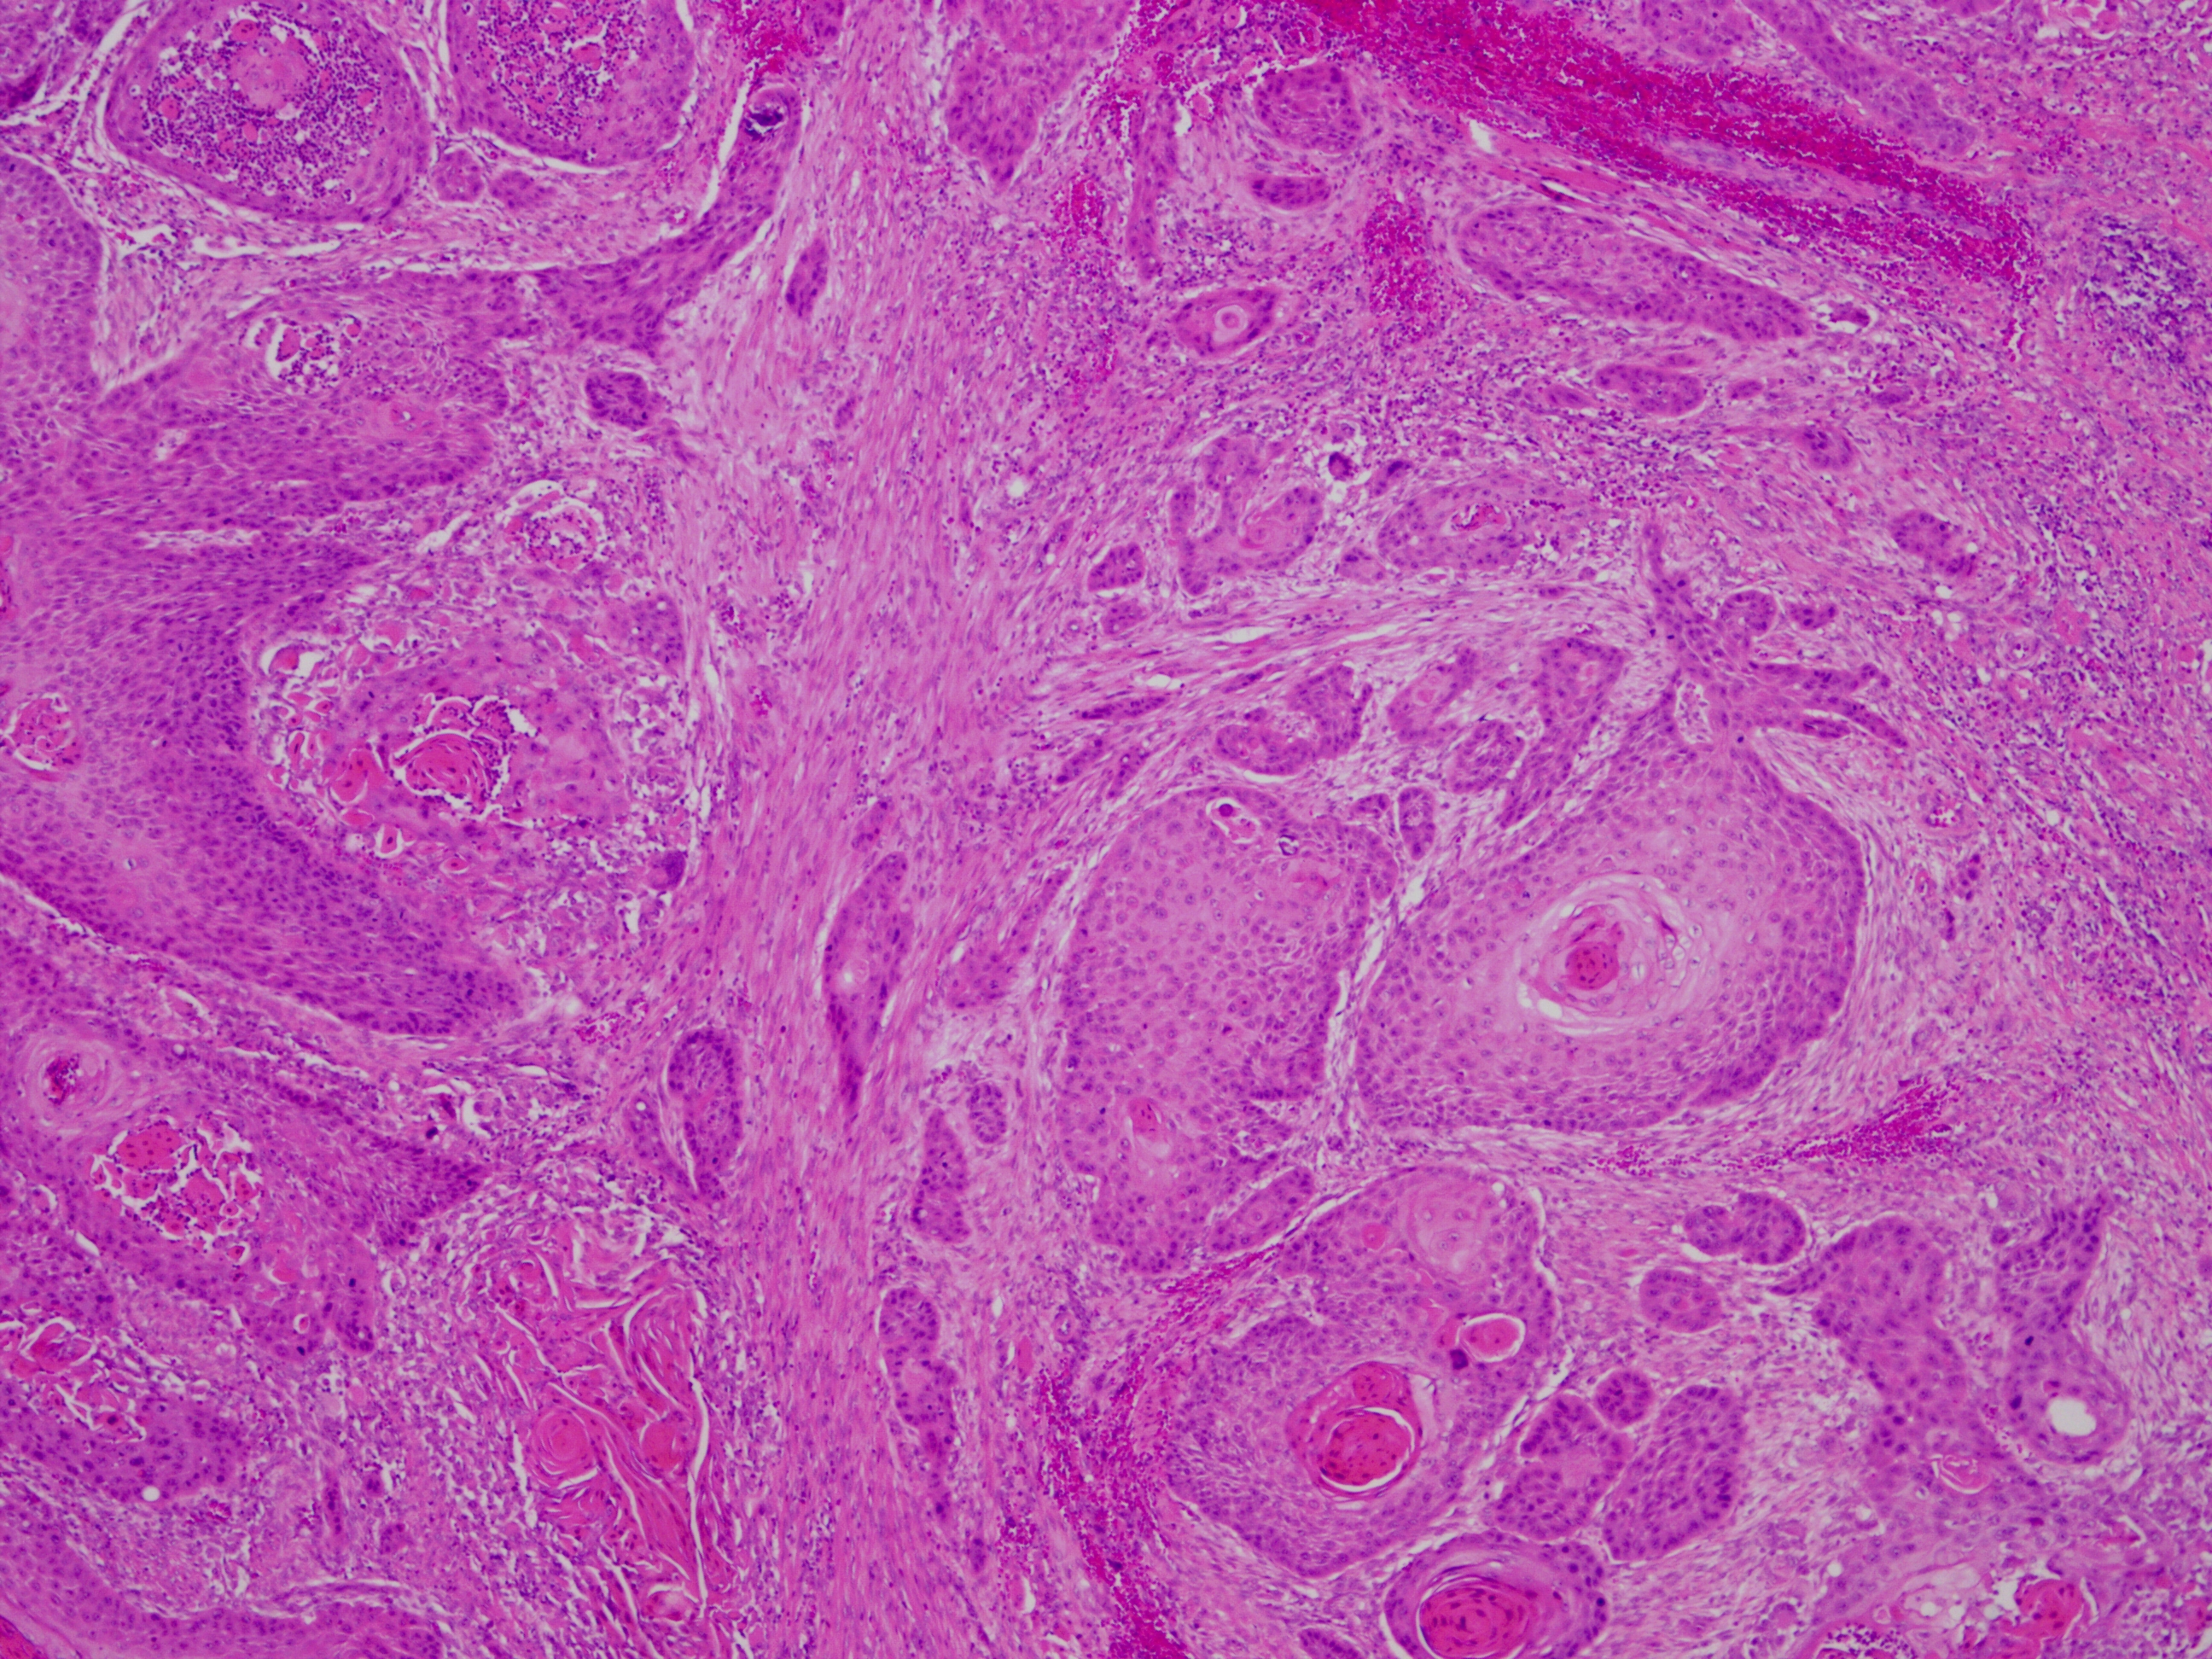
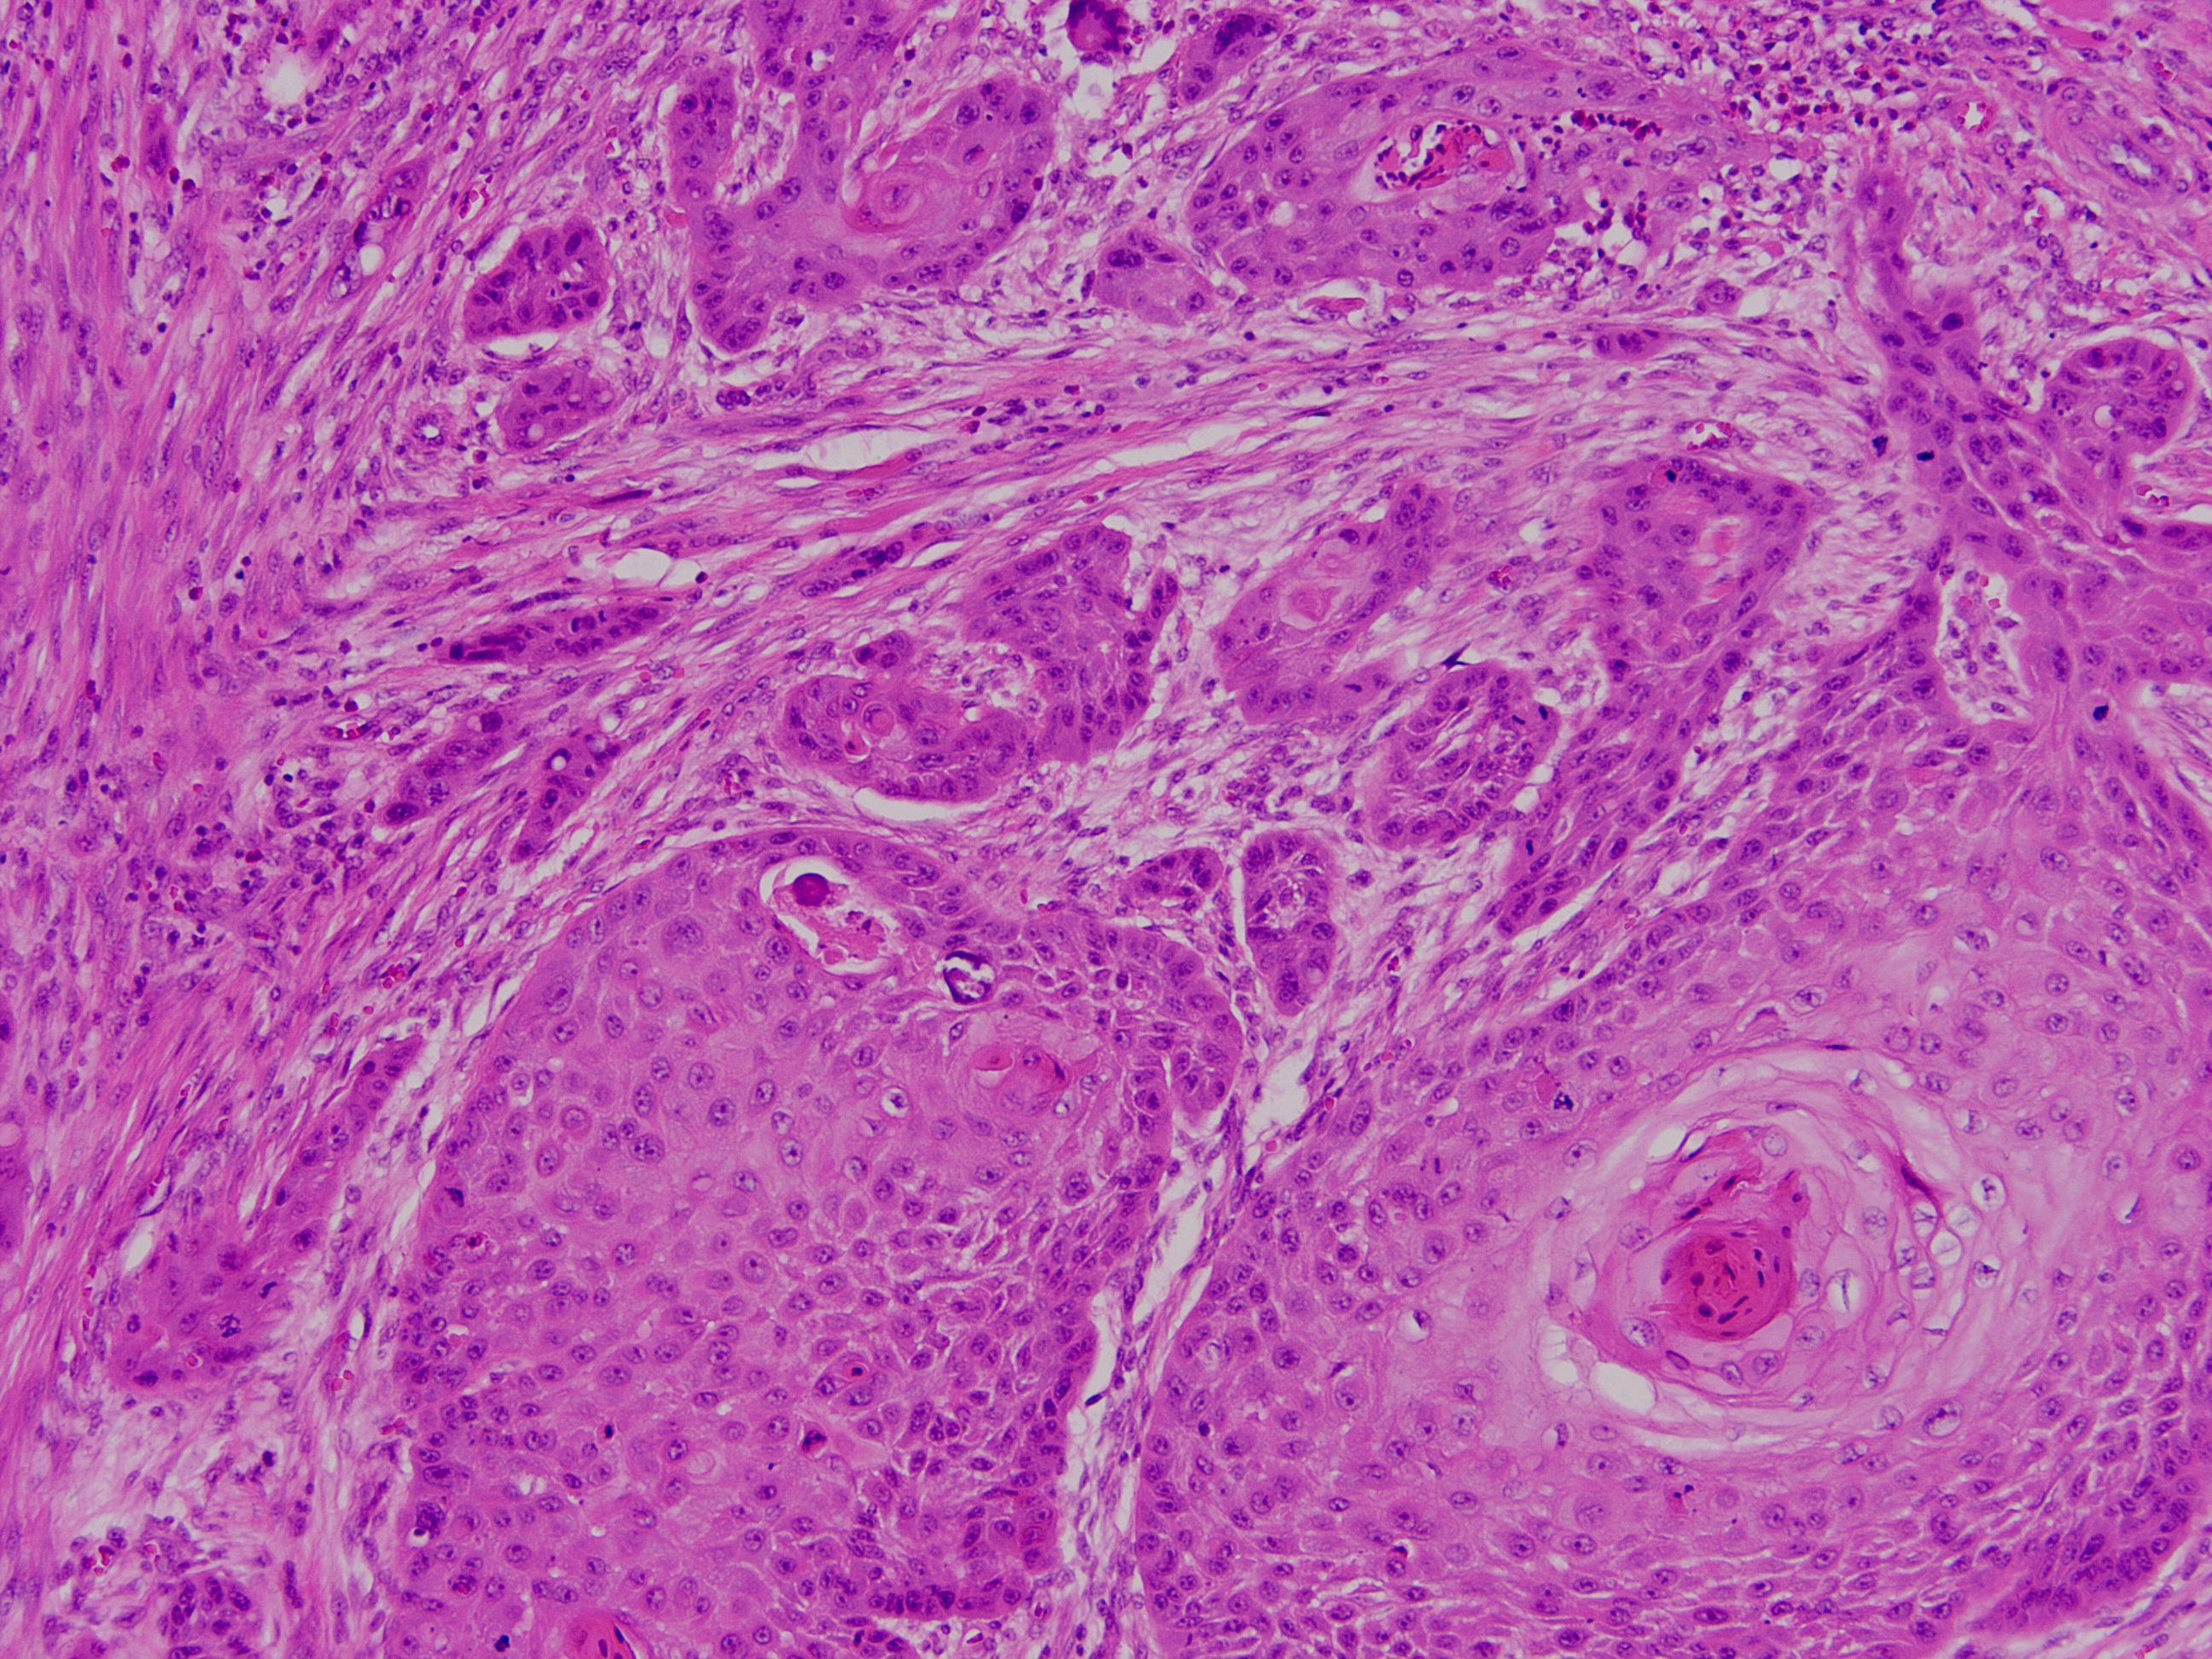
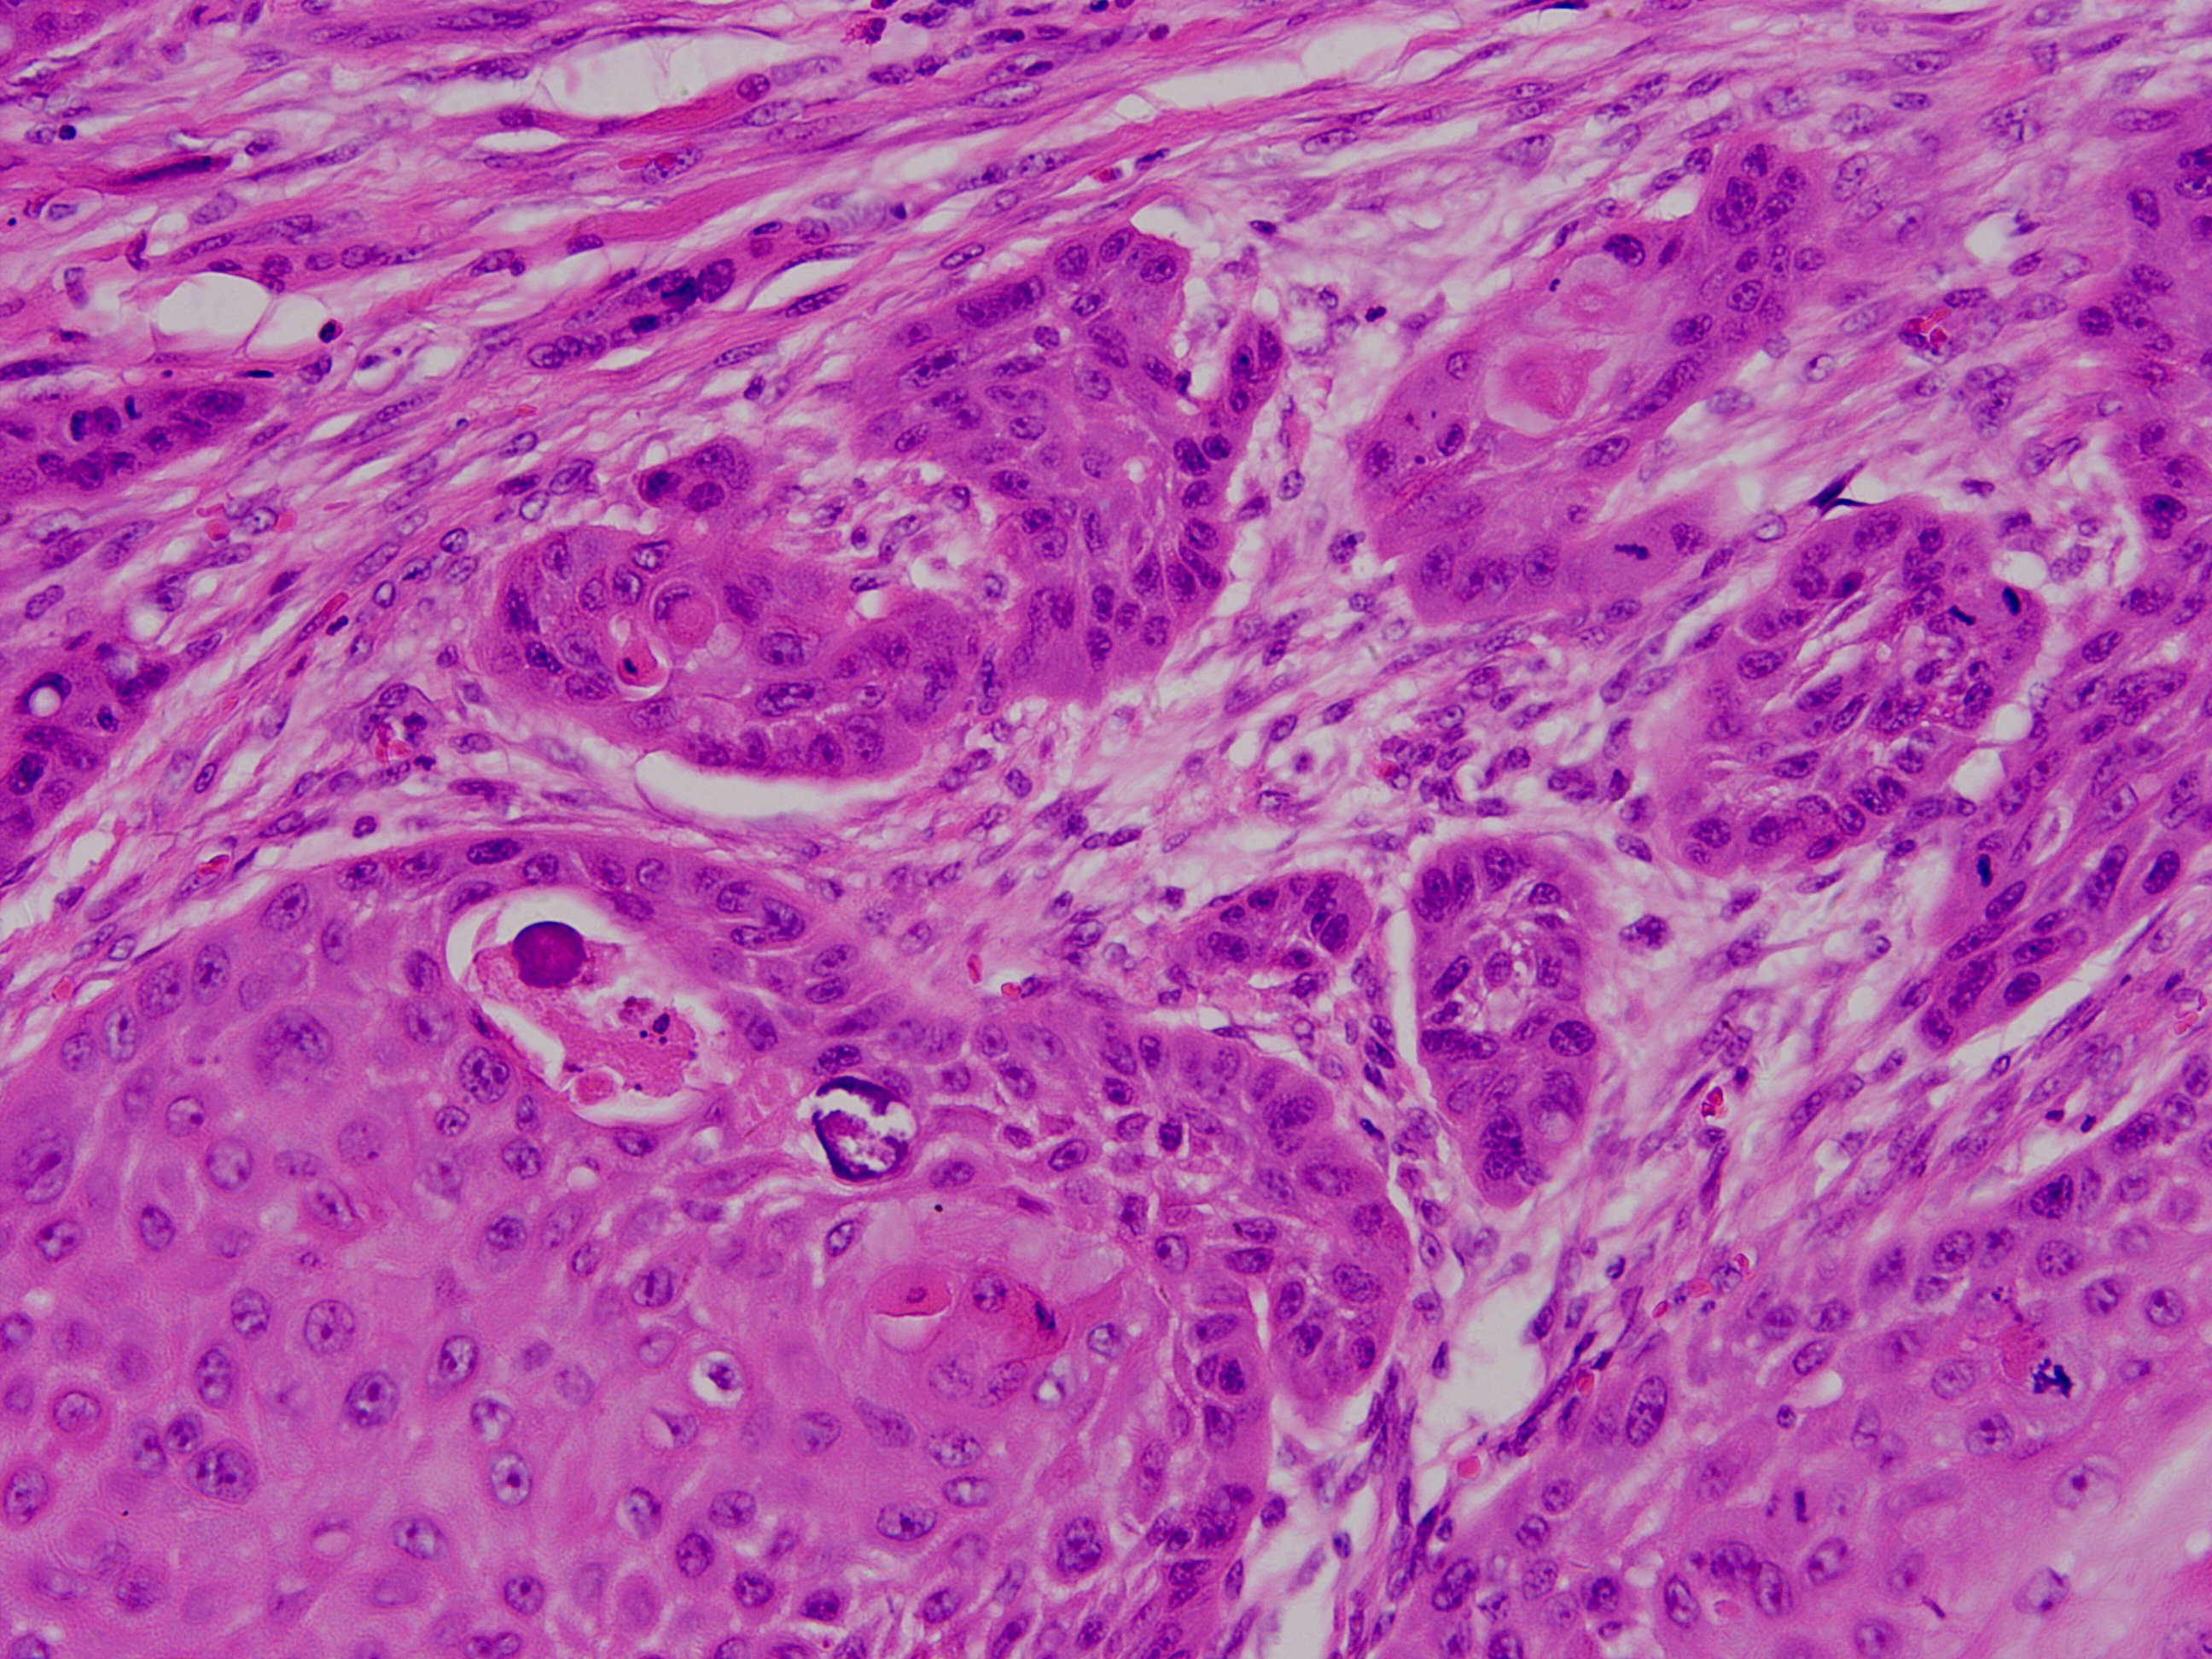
Hematoxylin and eosin section from the tongue, with the central part of the tumor photographed through the microscope at ×40, ×100 and ×200, in that order.
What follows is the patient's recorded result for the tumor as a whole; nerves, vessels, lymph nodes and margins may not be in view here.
Pathology gave a diagnosis of squamous cell carcinoma (SCC), well differentiated. Recorded findings include perineural invasion and regional lymph node metastasis. The record does not list vascular invasion. The surgical margin was recorded as negative.